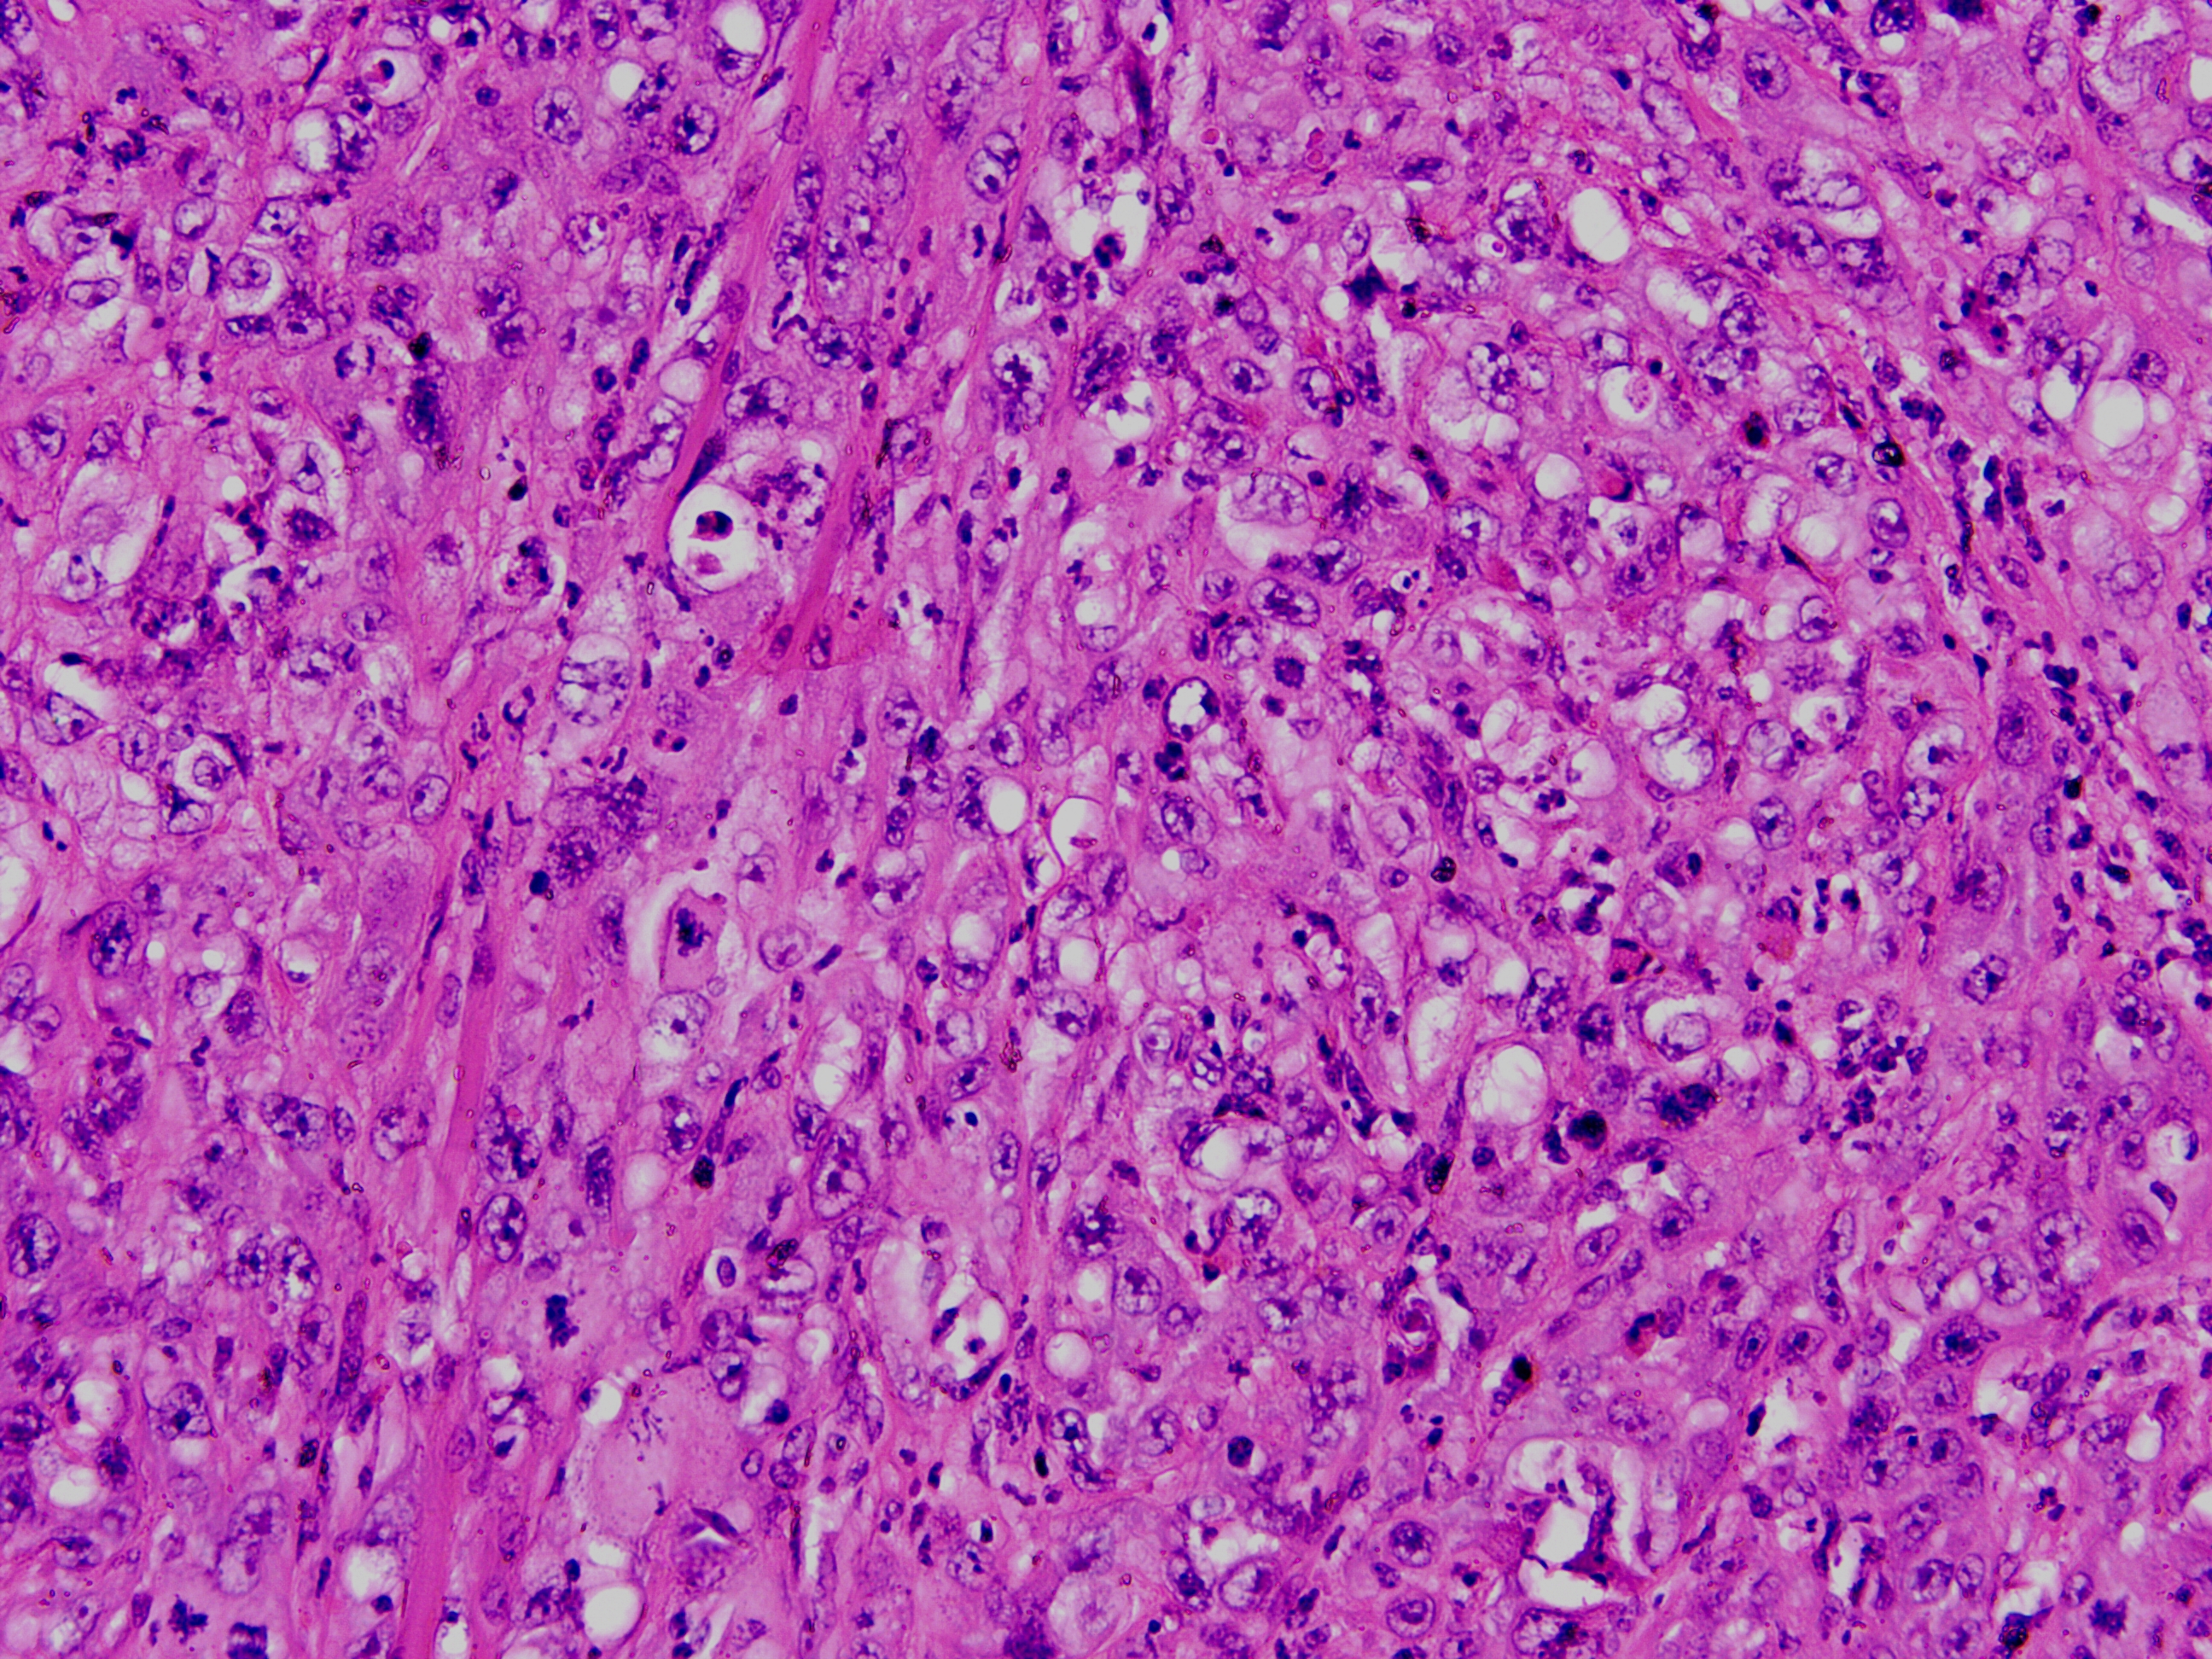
Figure 1. H&E, original magnification ×200.
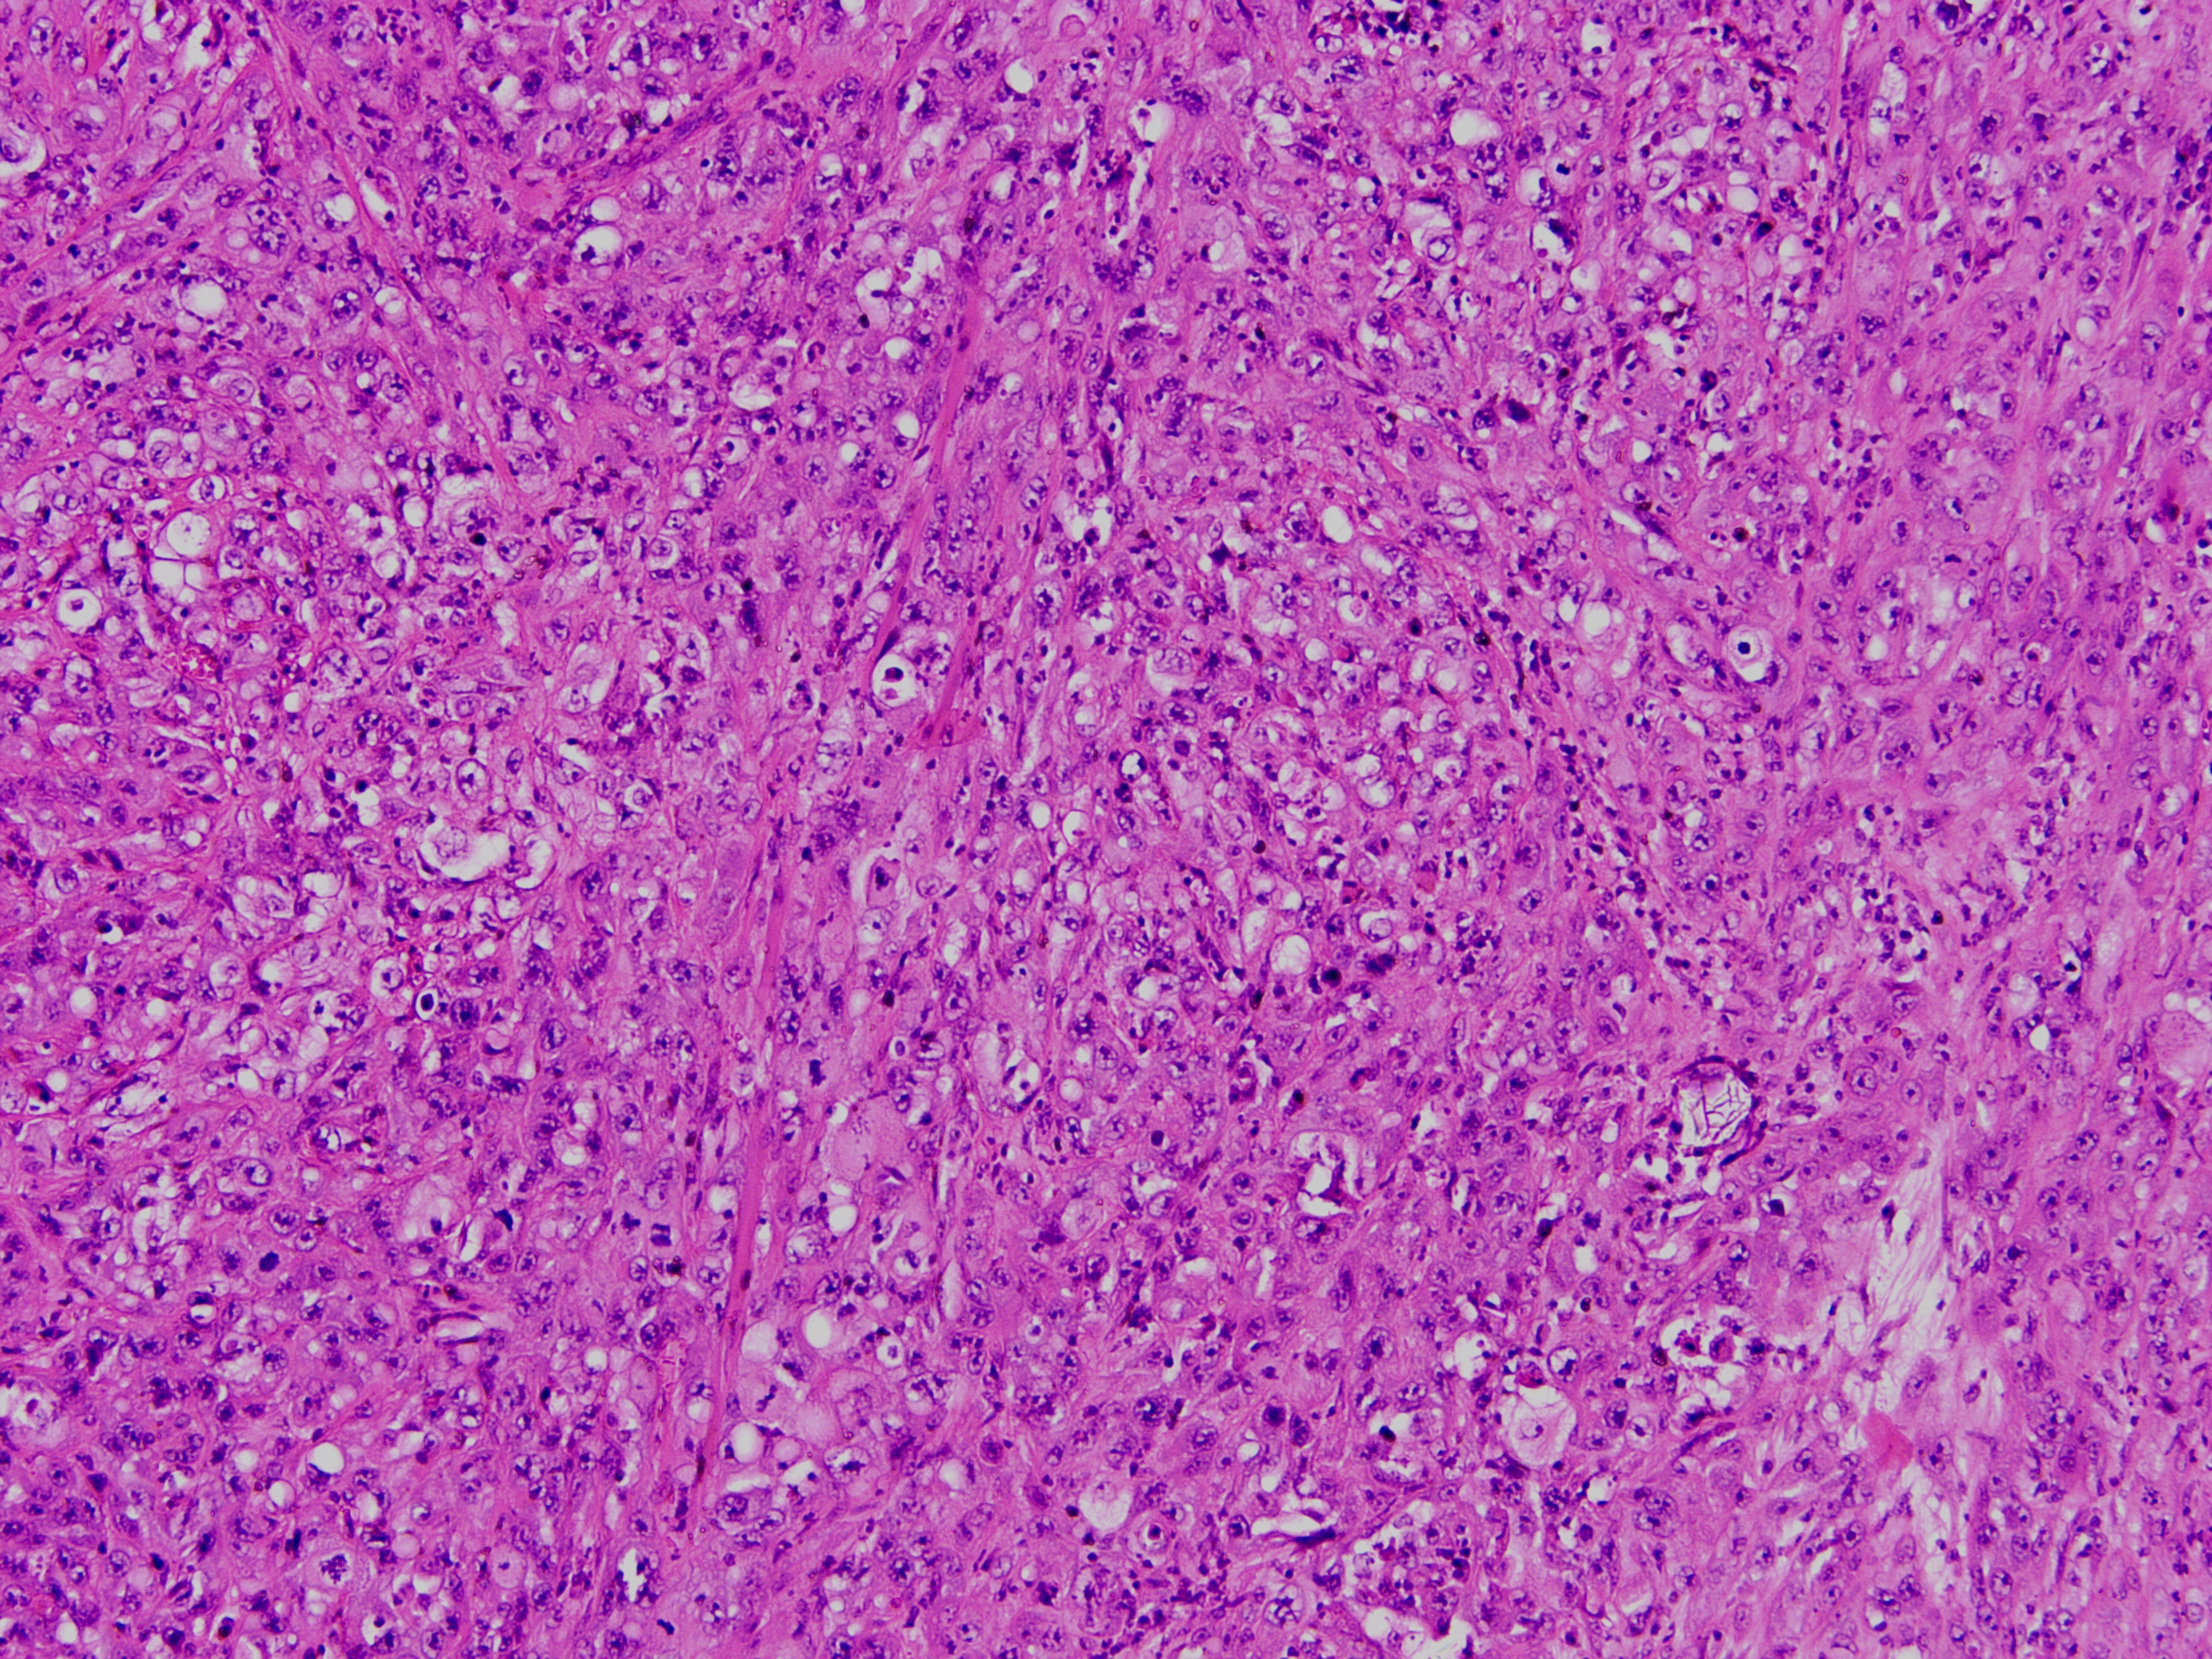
Figure 2. H&E, original magnification ×100.
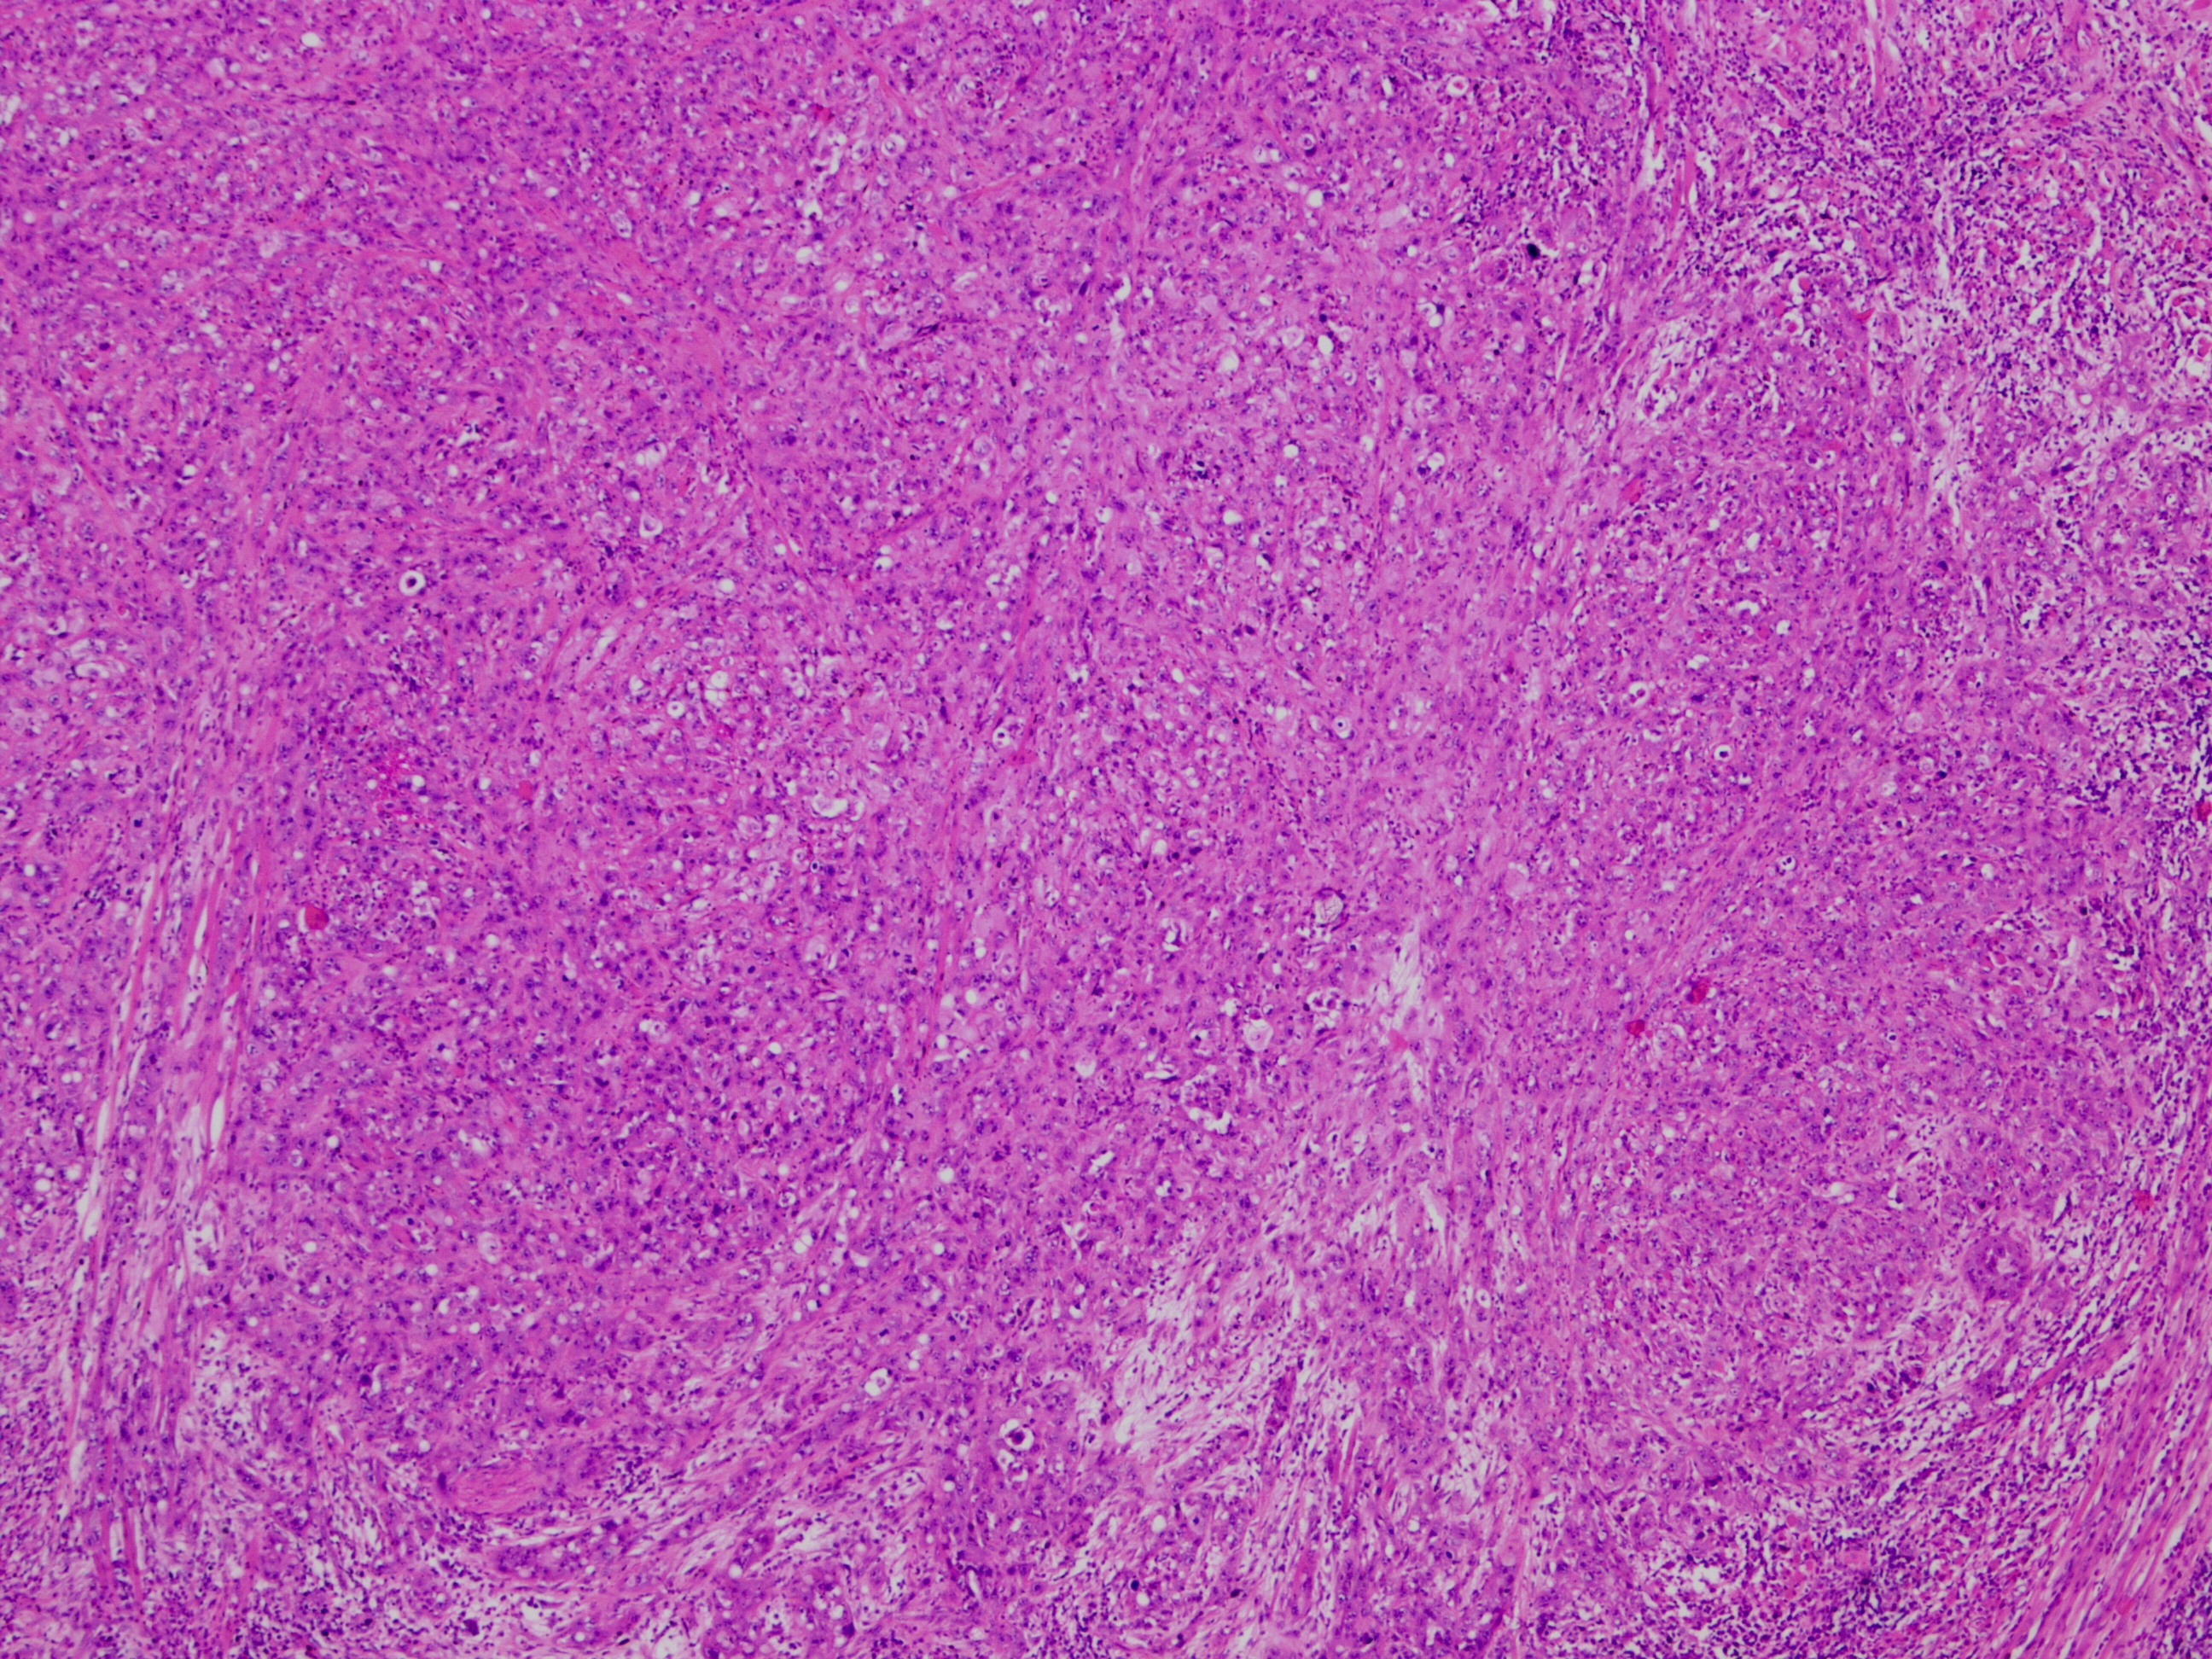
Figure 3. H&E, original magnification ×40.
H&E section from the tongue showing the center of the lesion.
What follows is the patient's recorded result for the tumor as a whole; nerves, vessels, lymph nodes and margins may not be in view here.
The recorded diagnosis is poorly differentiated squamous cell carcinoma (G3). No evidence of perineural invasion, intravascular tumor emboli or regional lymph node metastasis is recorded. The surgical margin was recorded as clear of tumor.